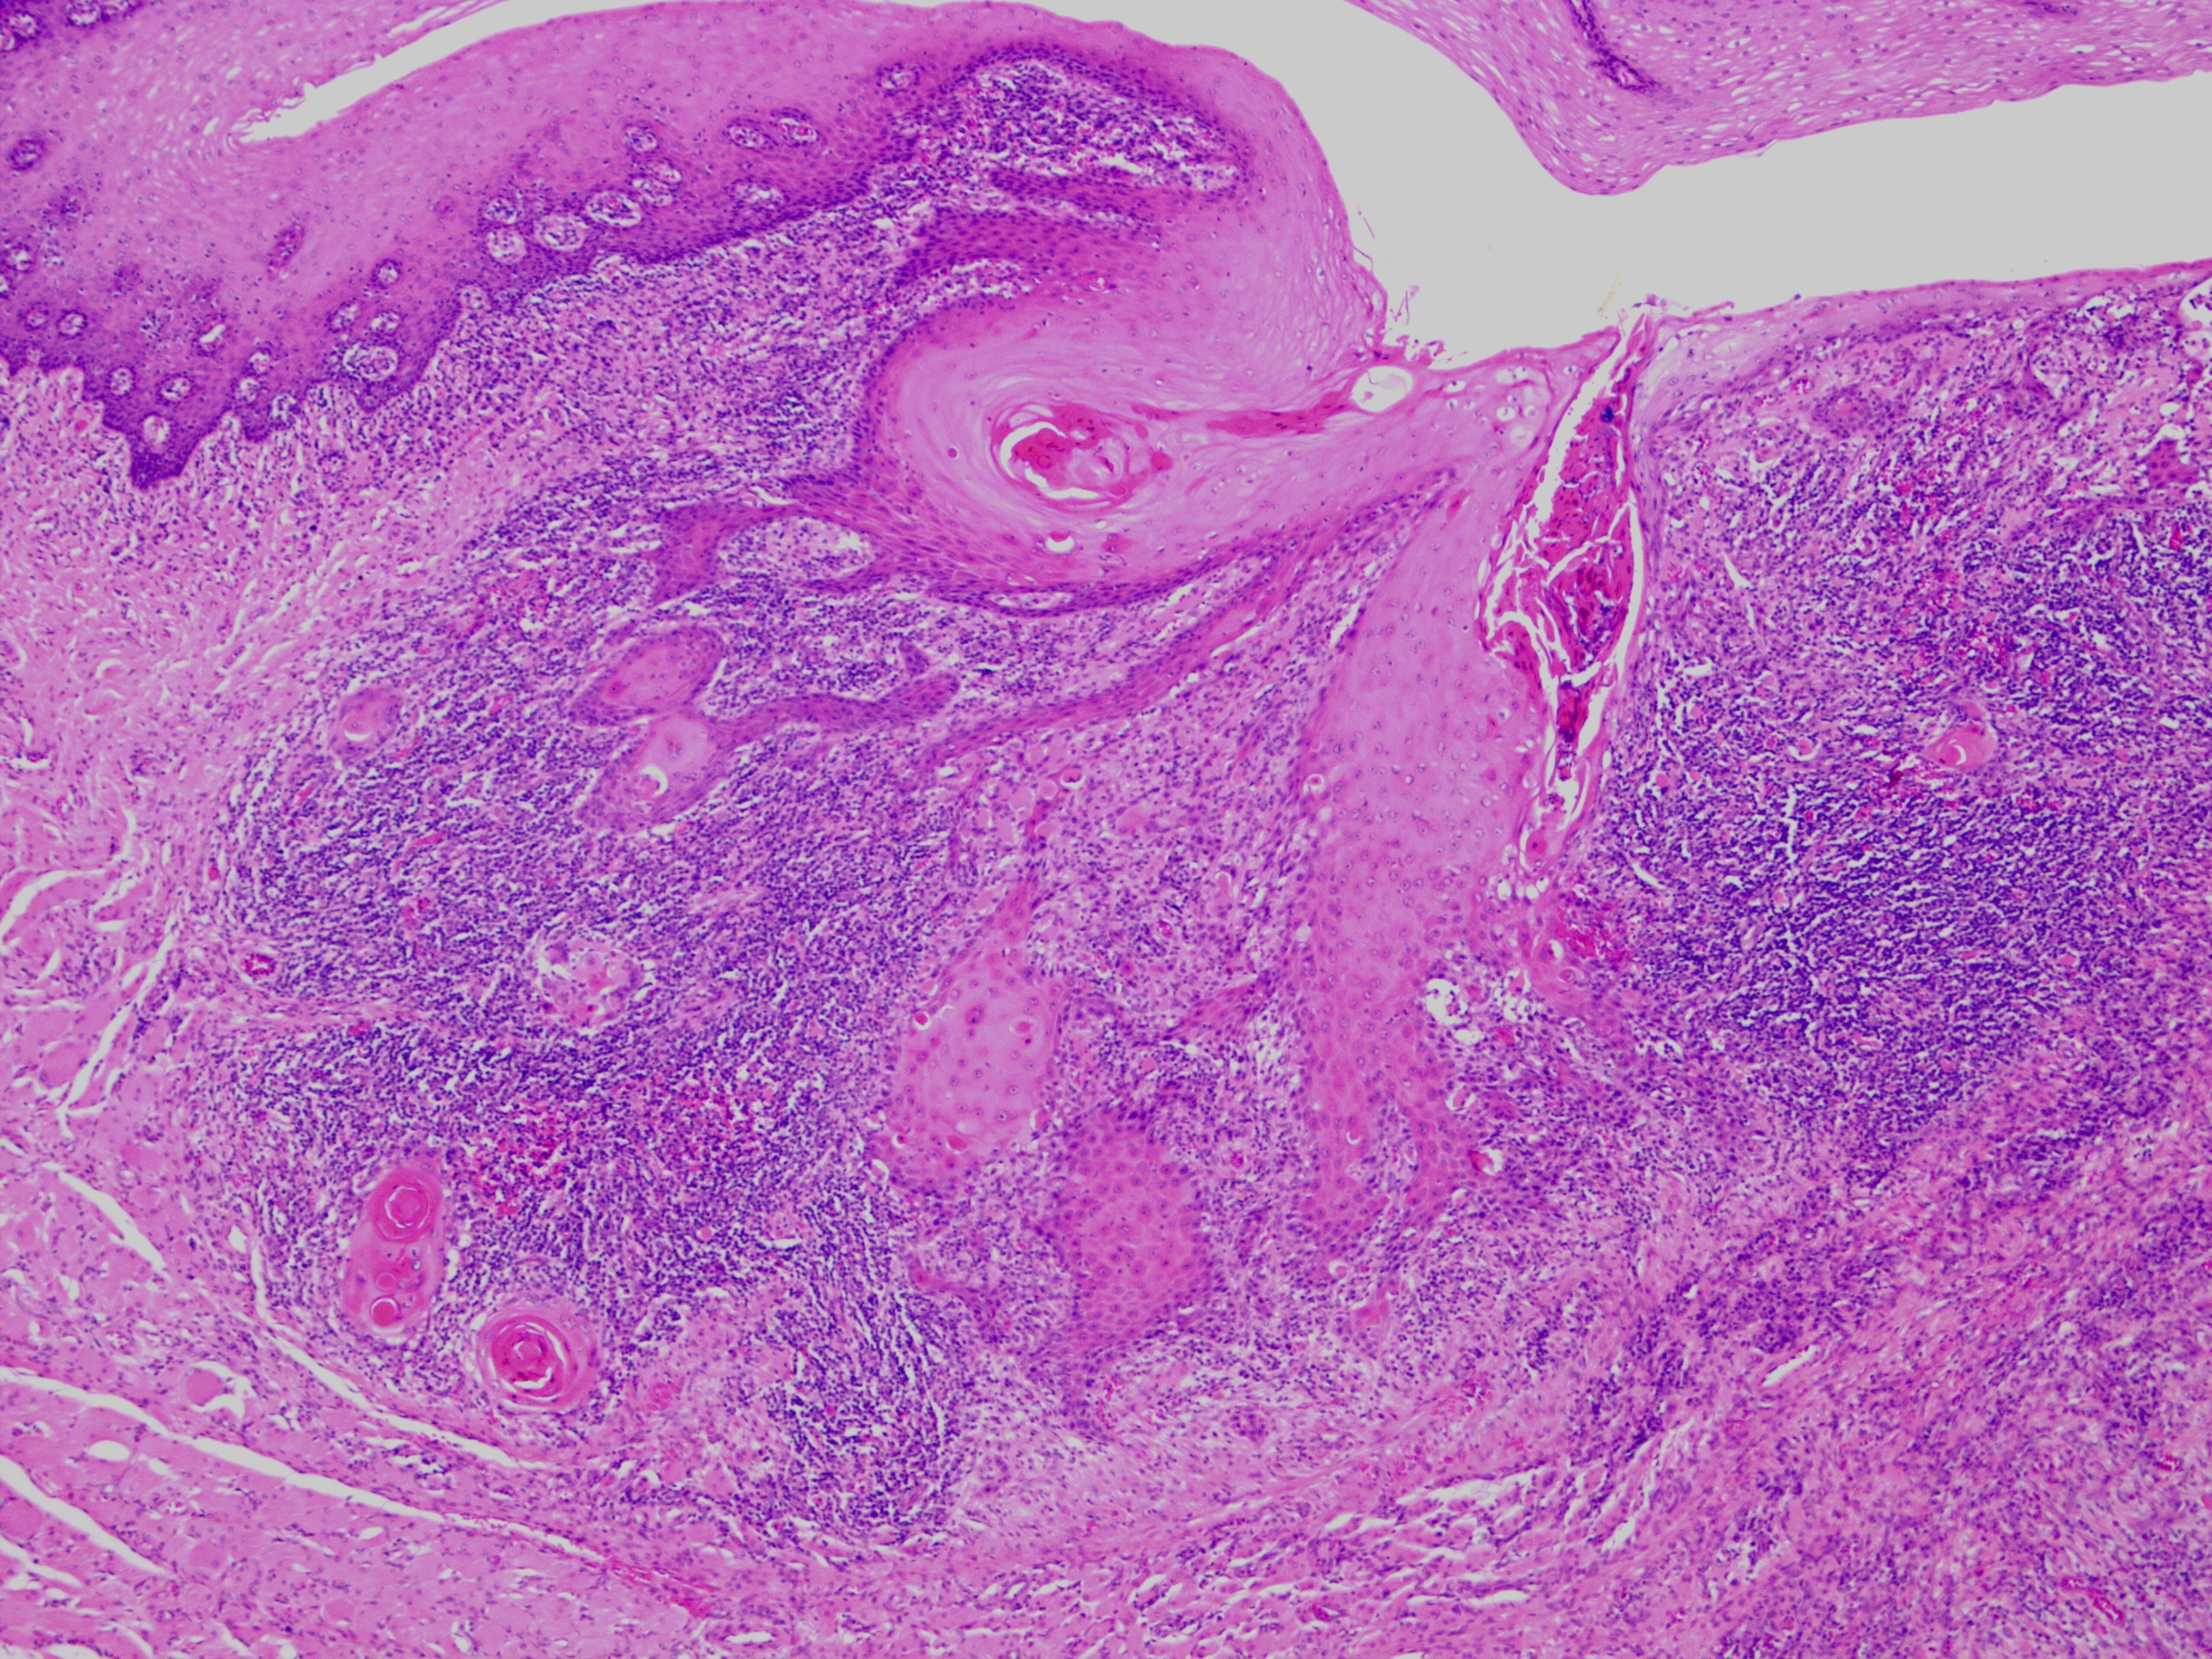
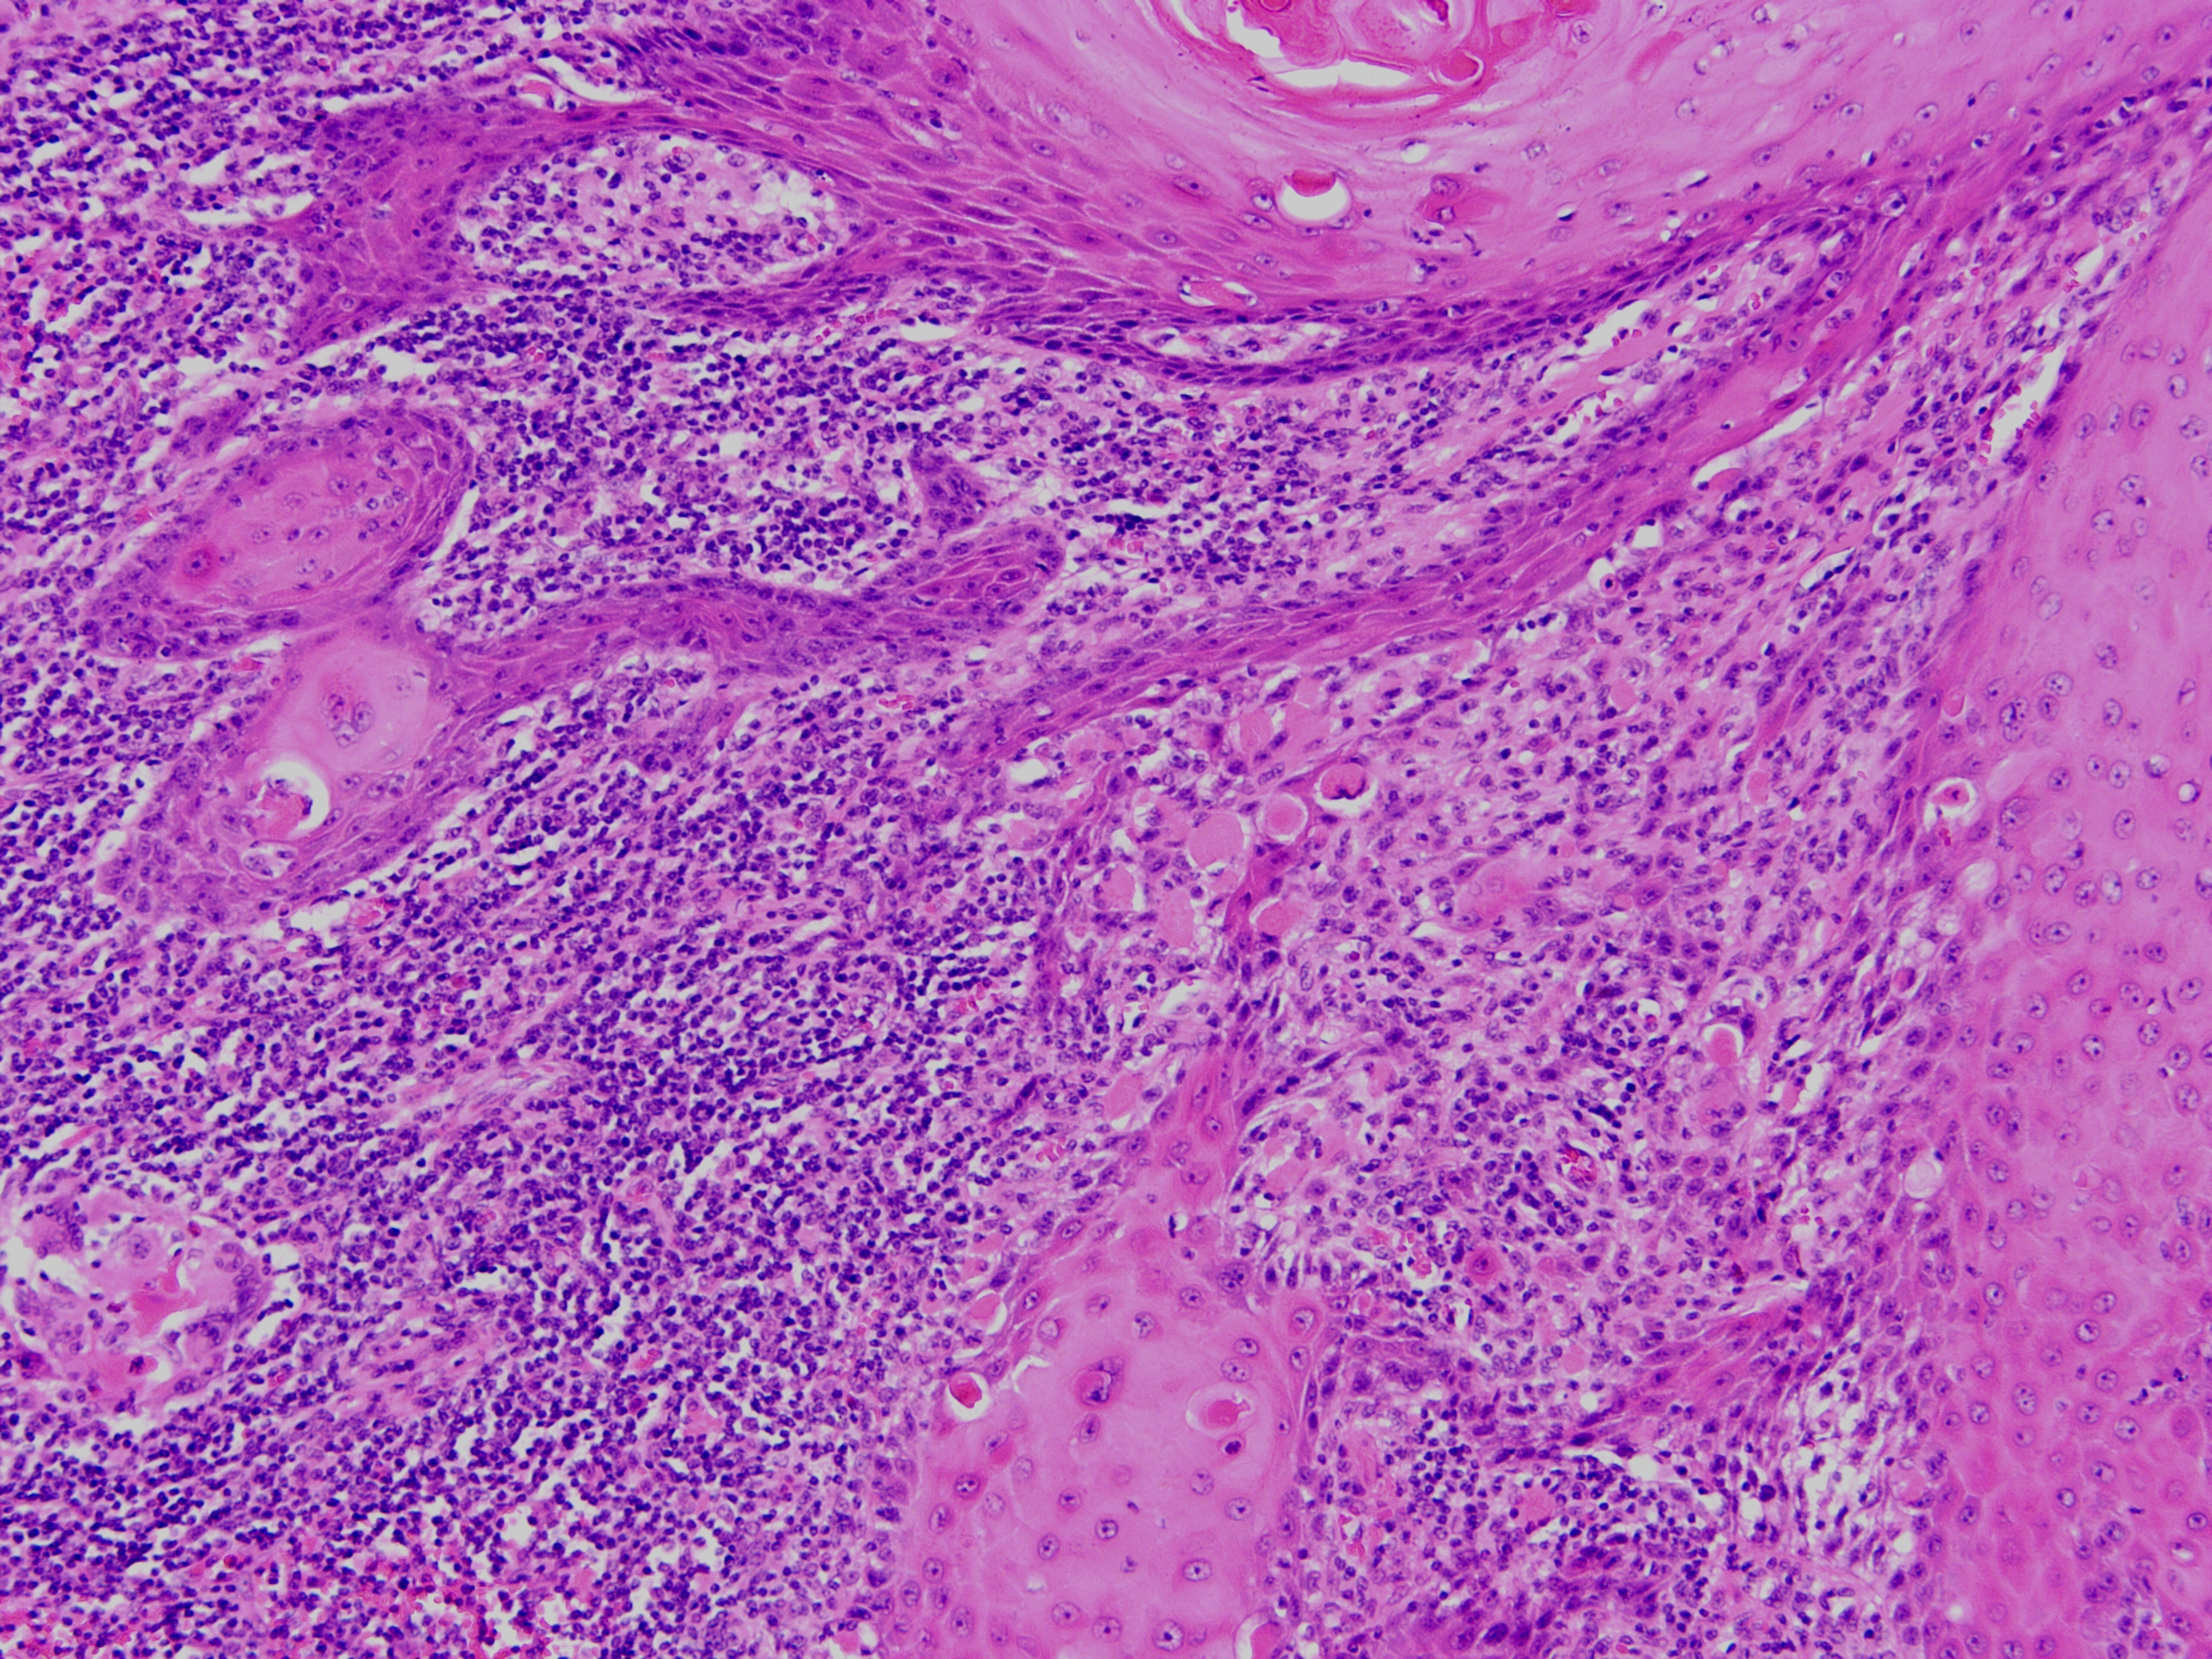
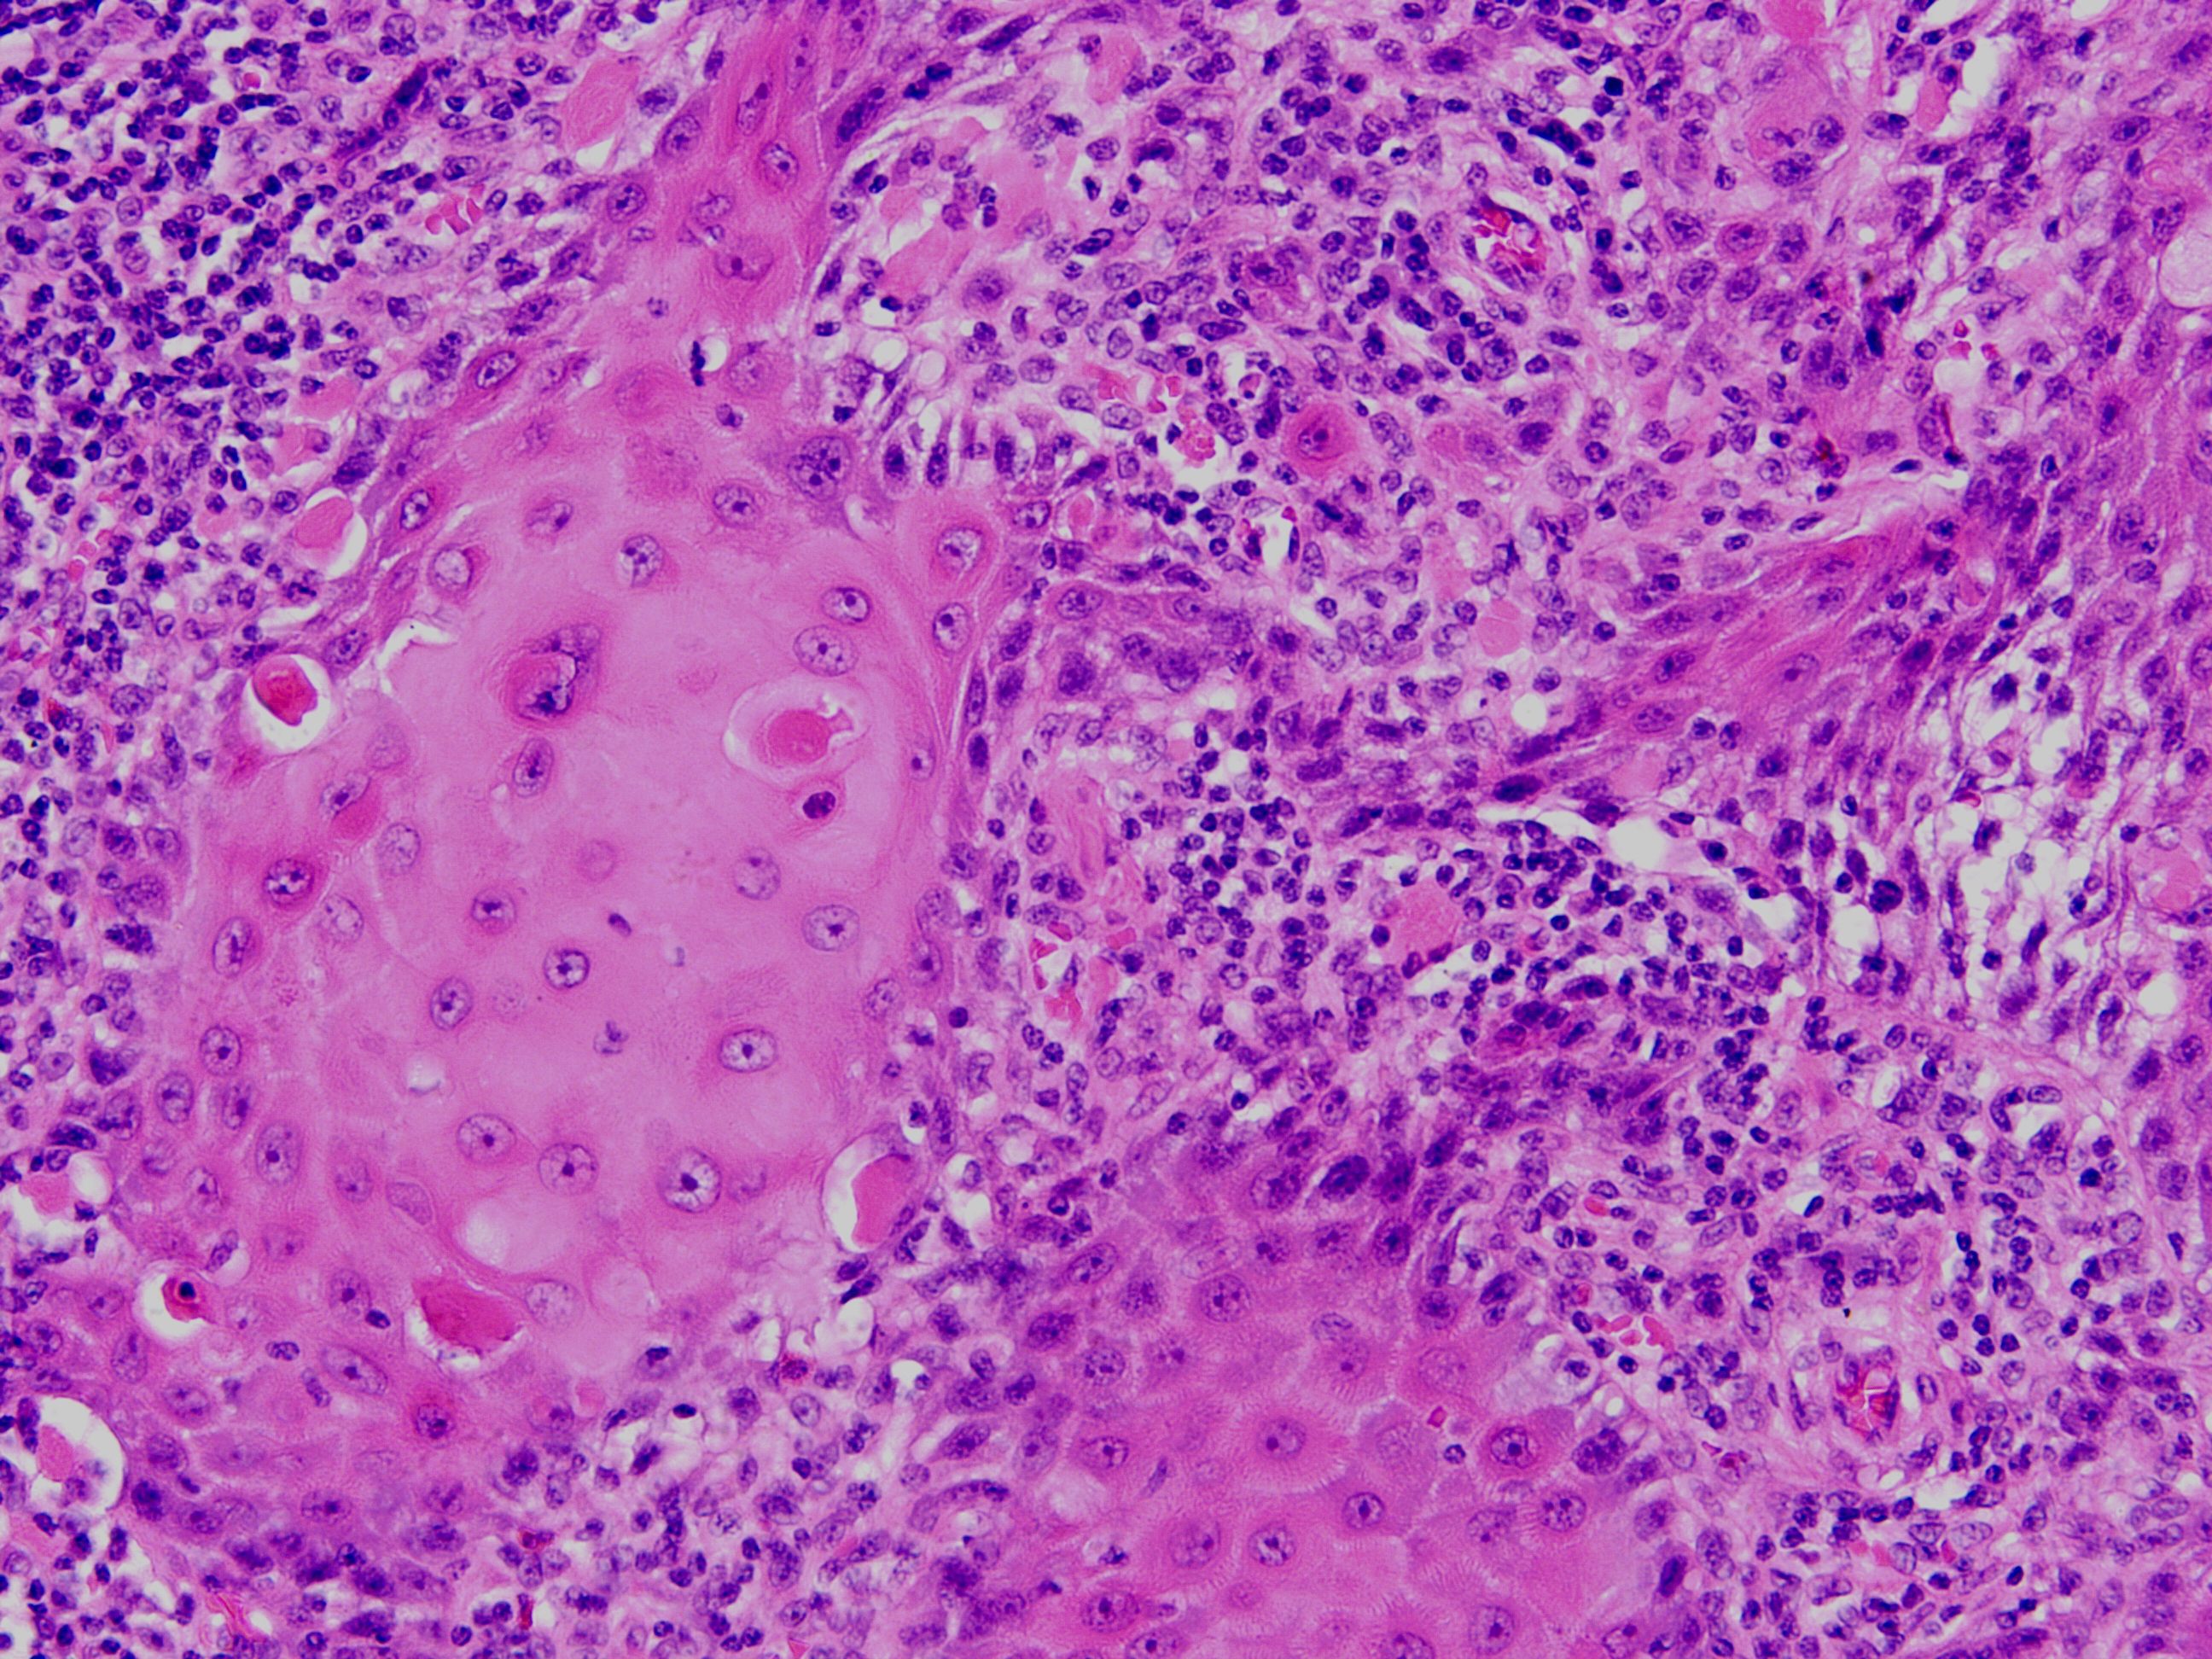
Three microscope photos with objectives of 4×, 10× and 20×, in that order: a lesion removed from the gingiva or jaw, stained with H&E, showing the lesion.
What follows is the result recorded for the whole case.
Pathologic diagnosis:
Squamous cell carcinoma, well differentiated.